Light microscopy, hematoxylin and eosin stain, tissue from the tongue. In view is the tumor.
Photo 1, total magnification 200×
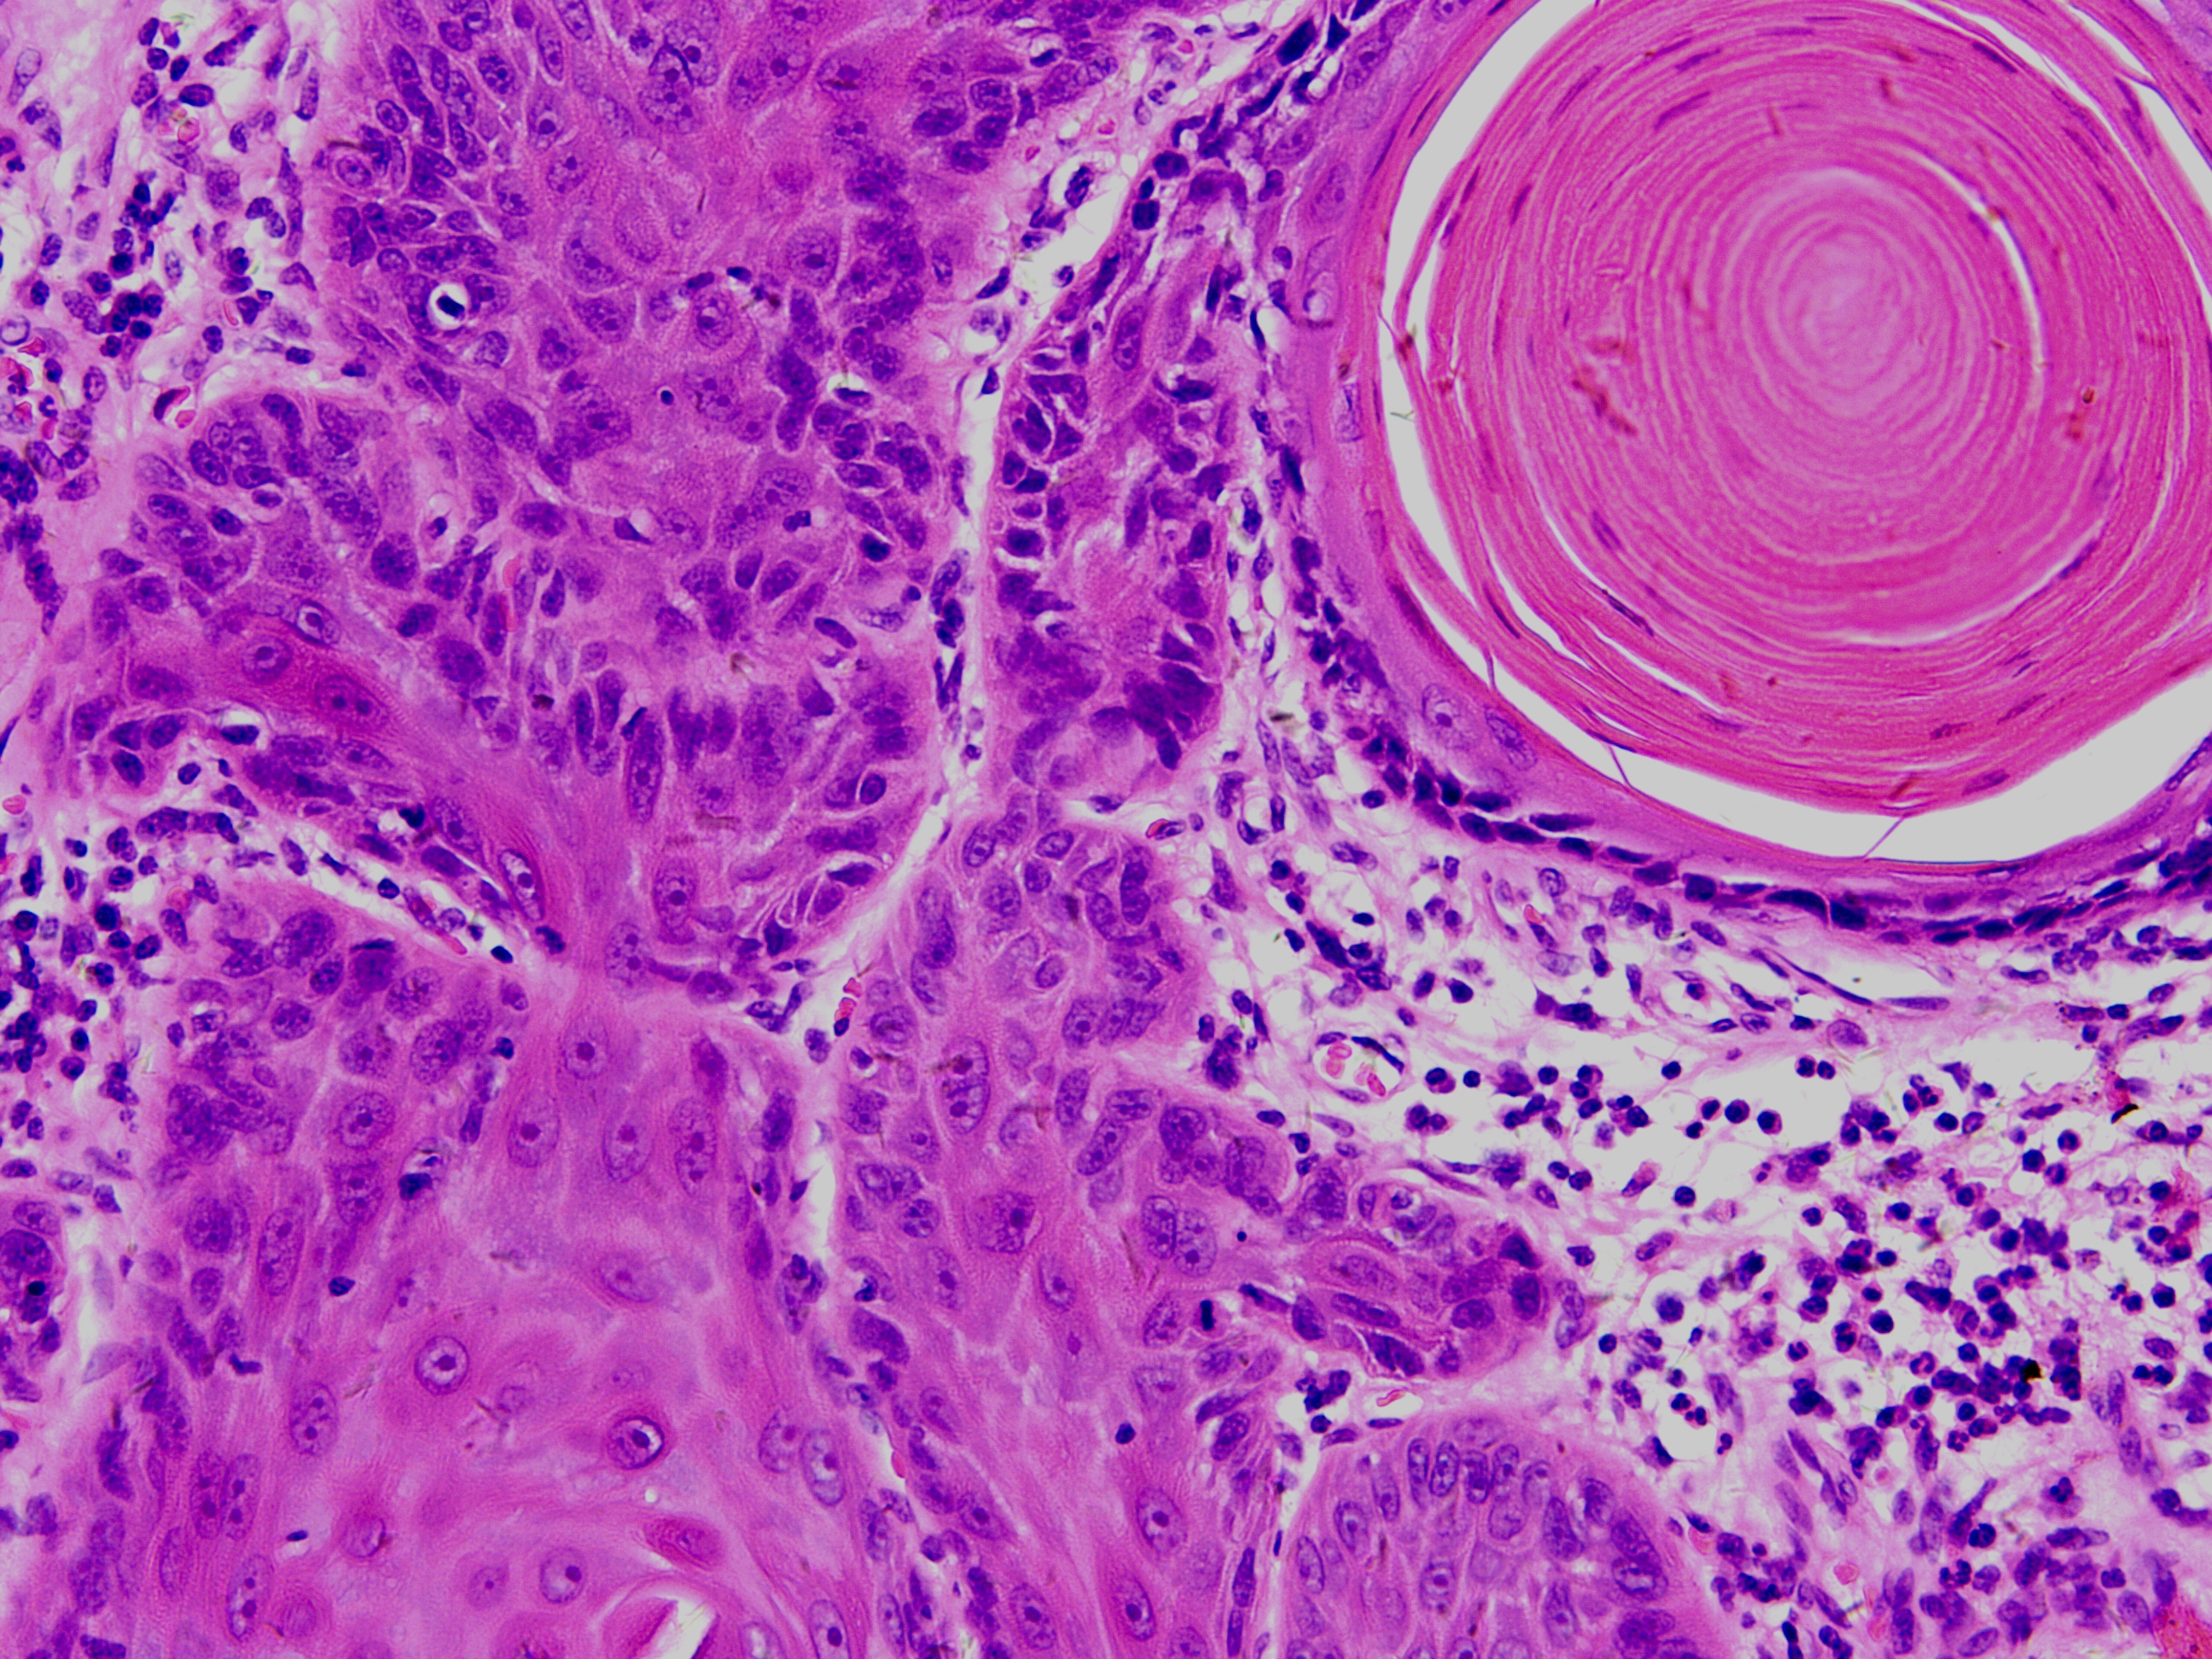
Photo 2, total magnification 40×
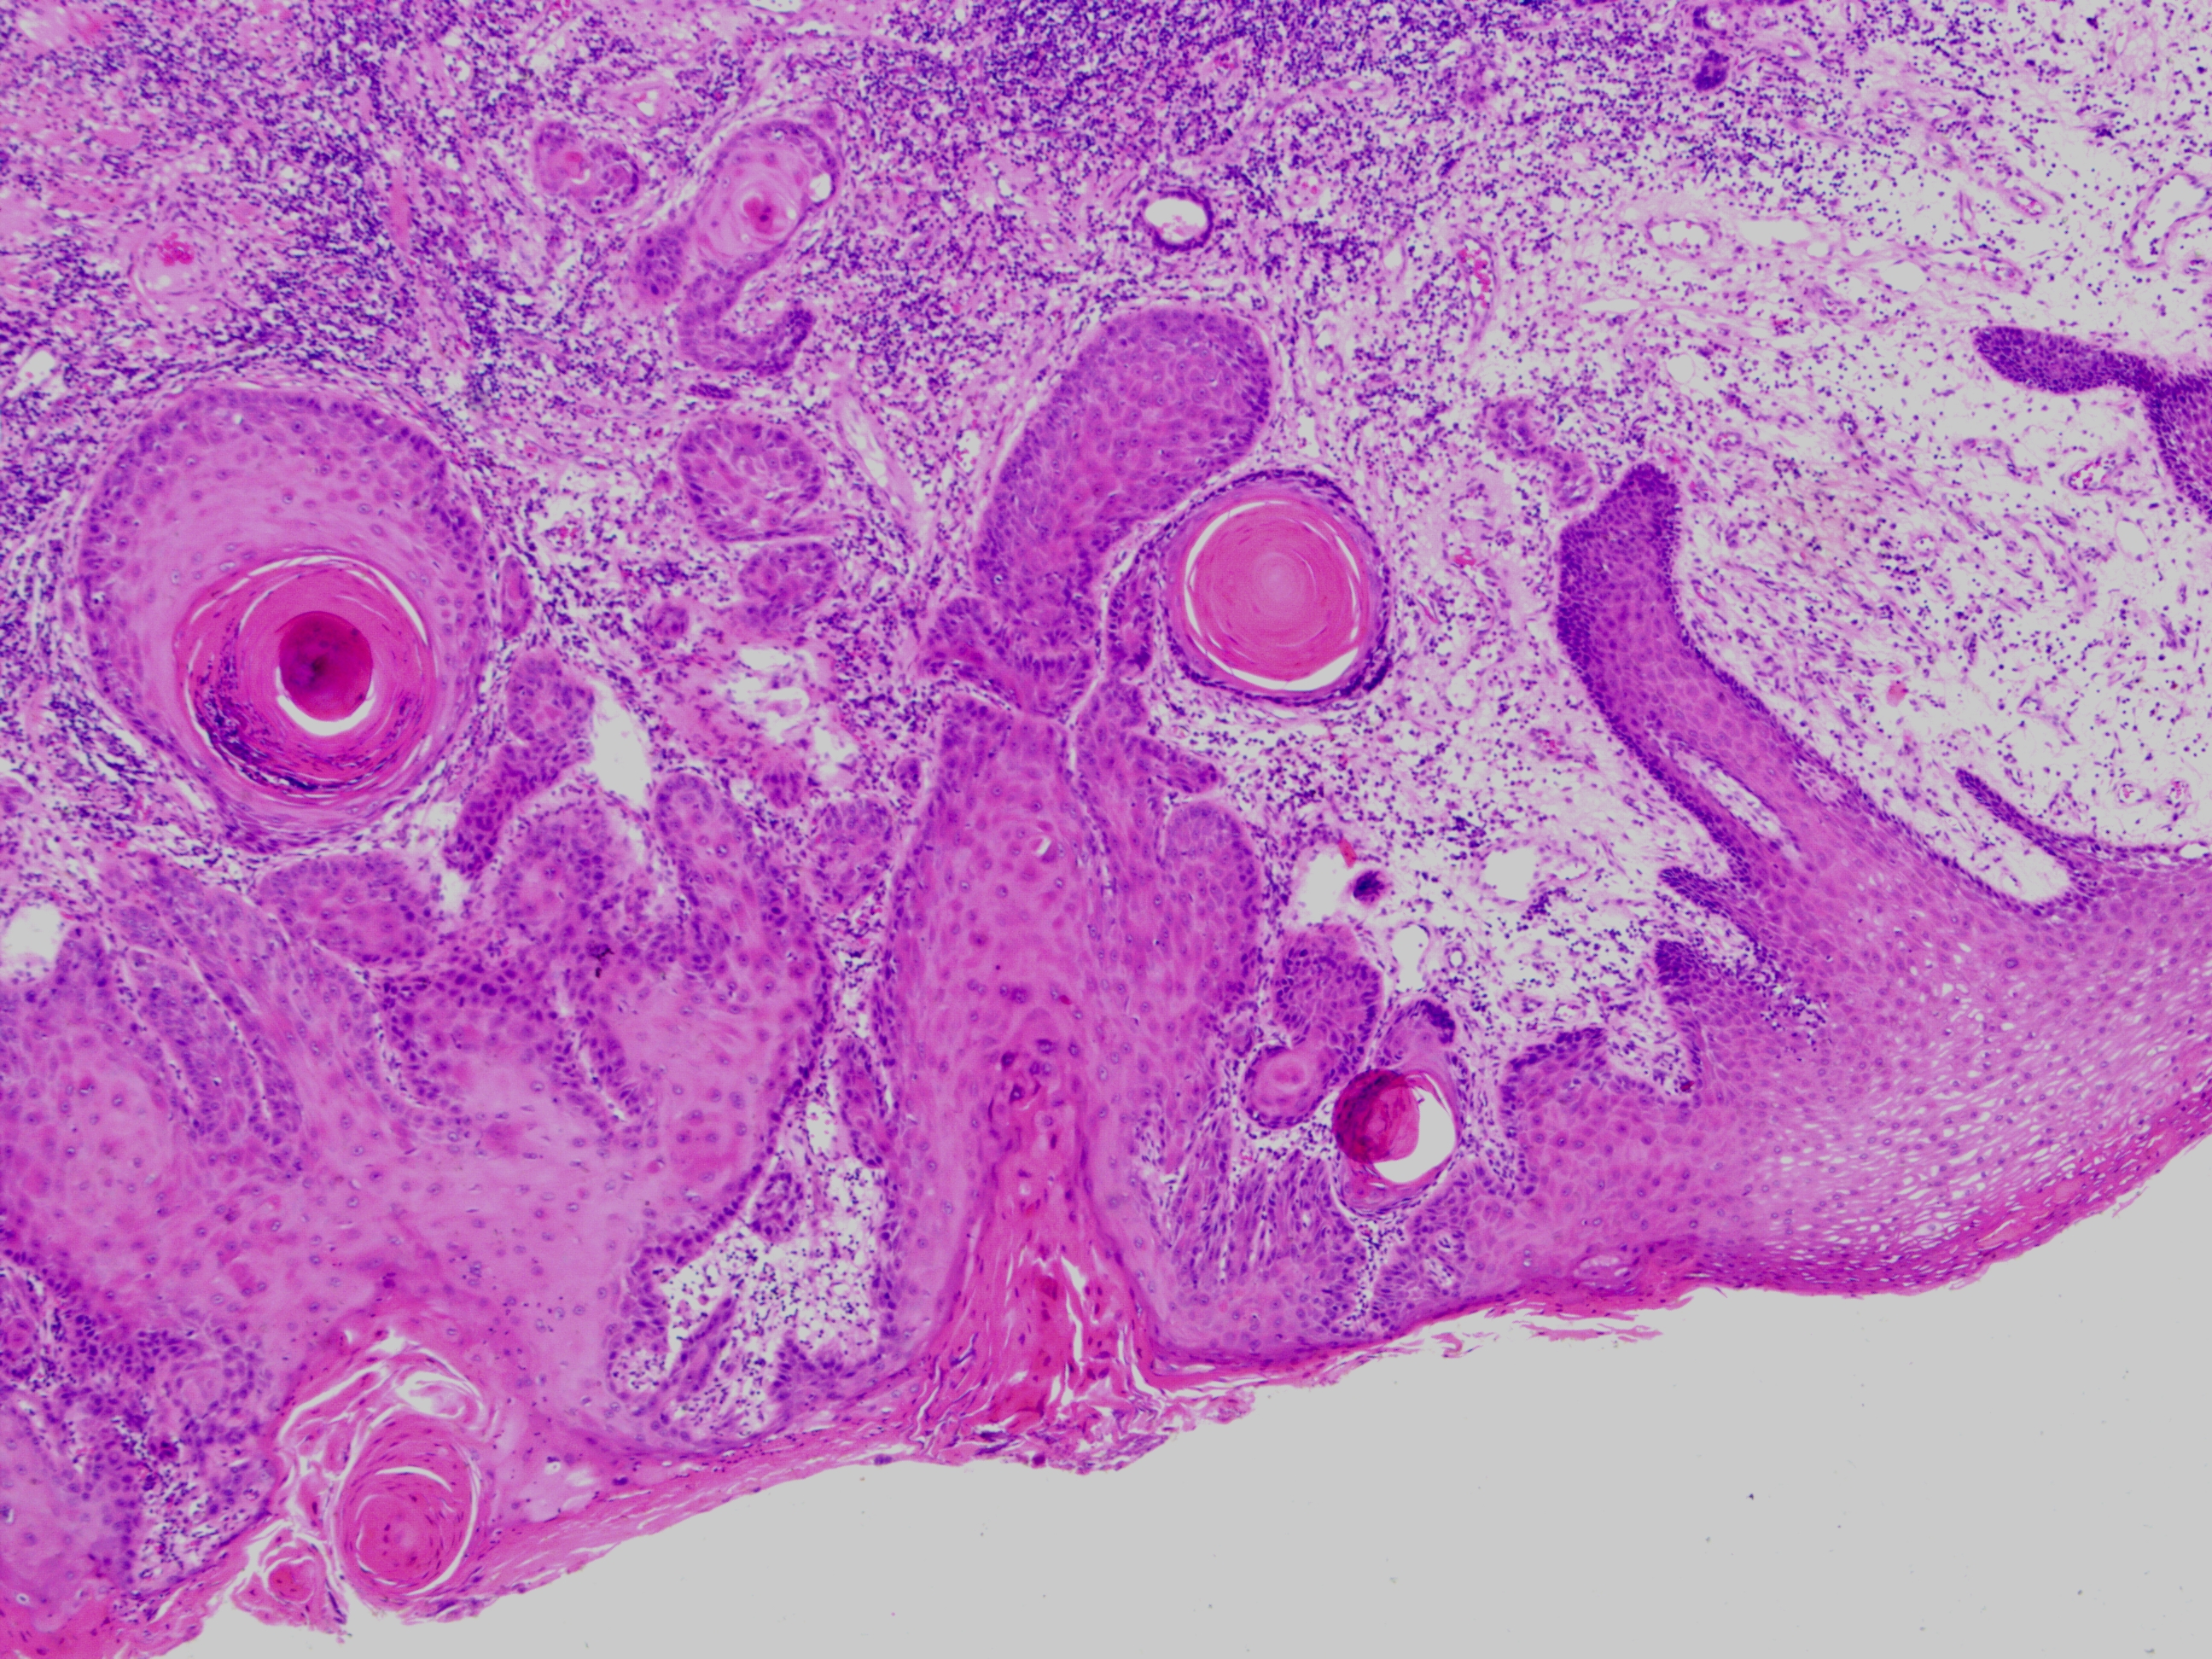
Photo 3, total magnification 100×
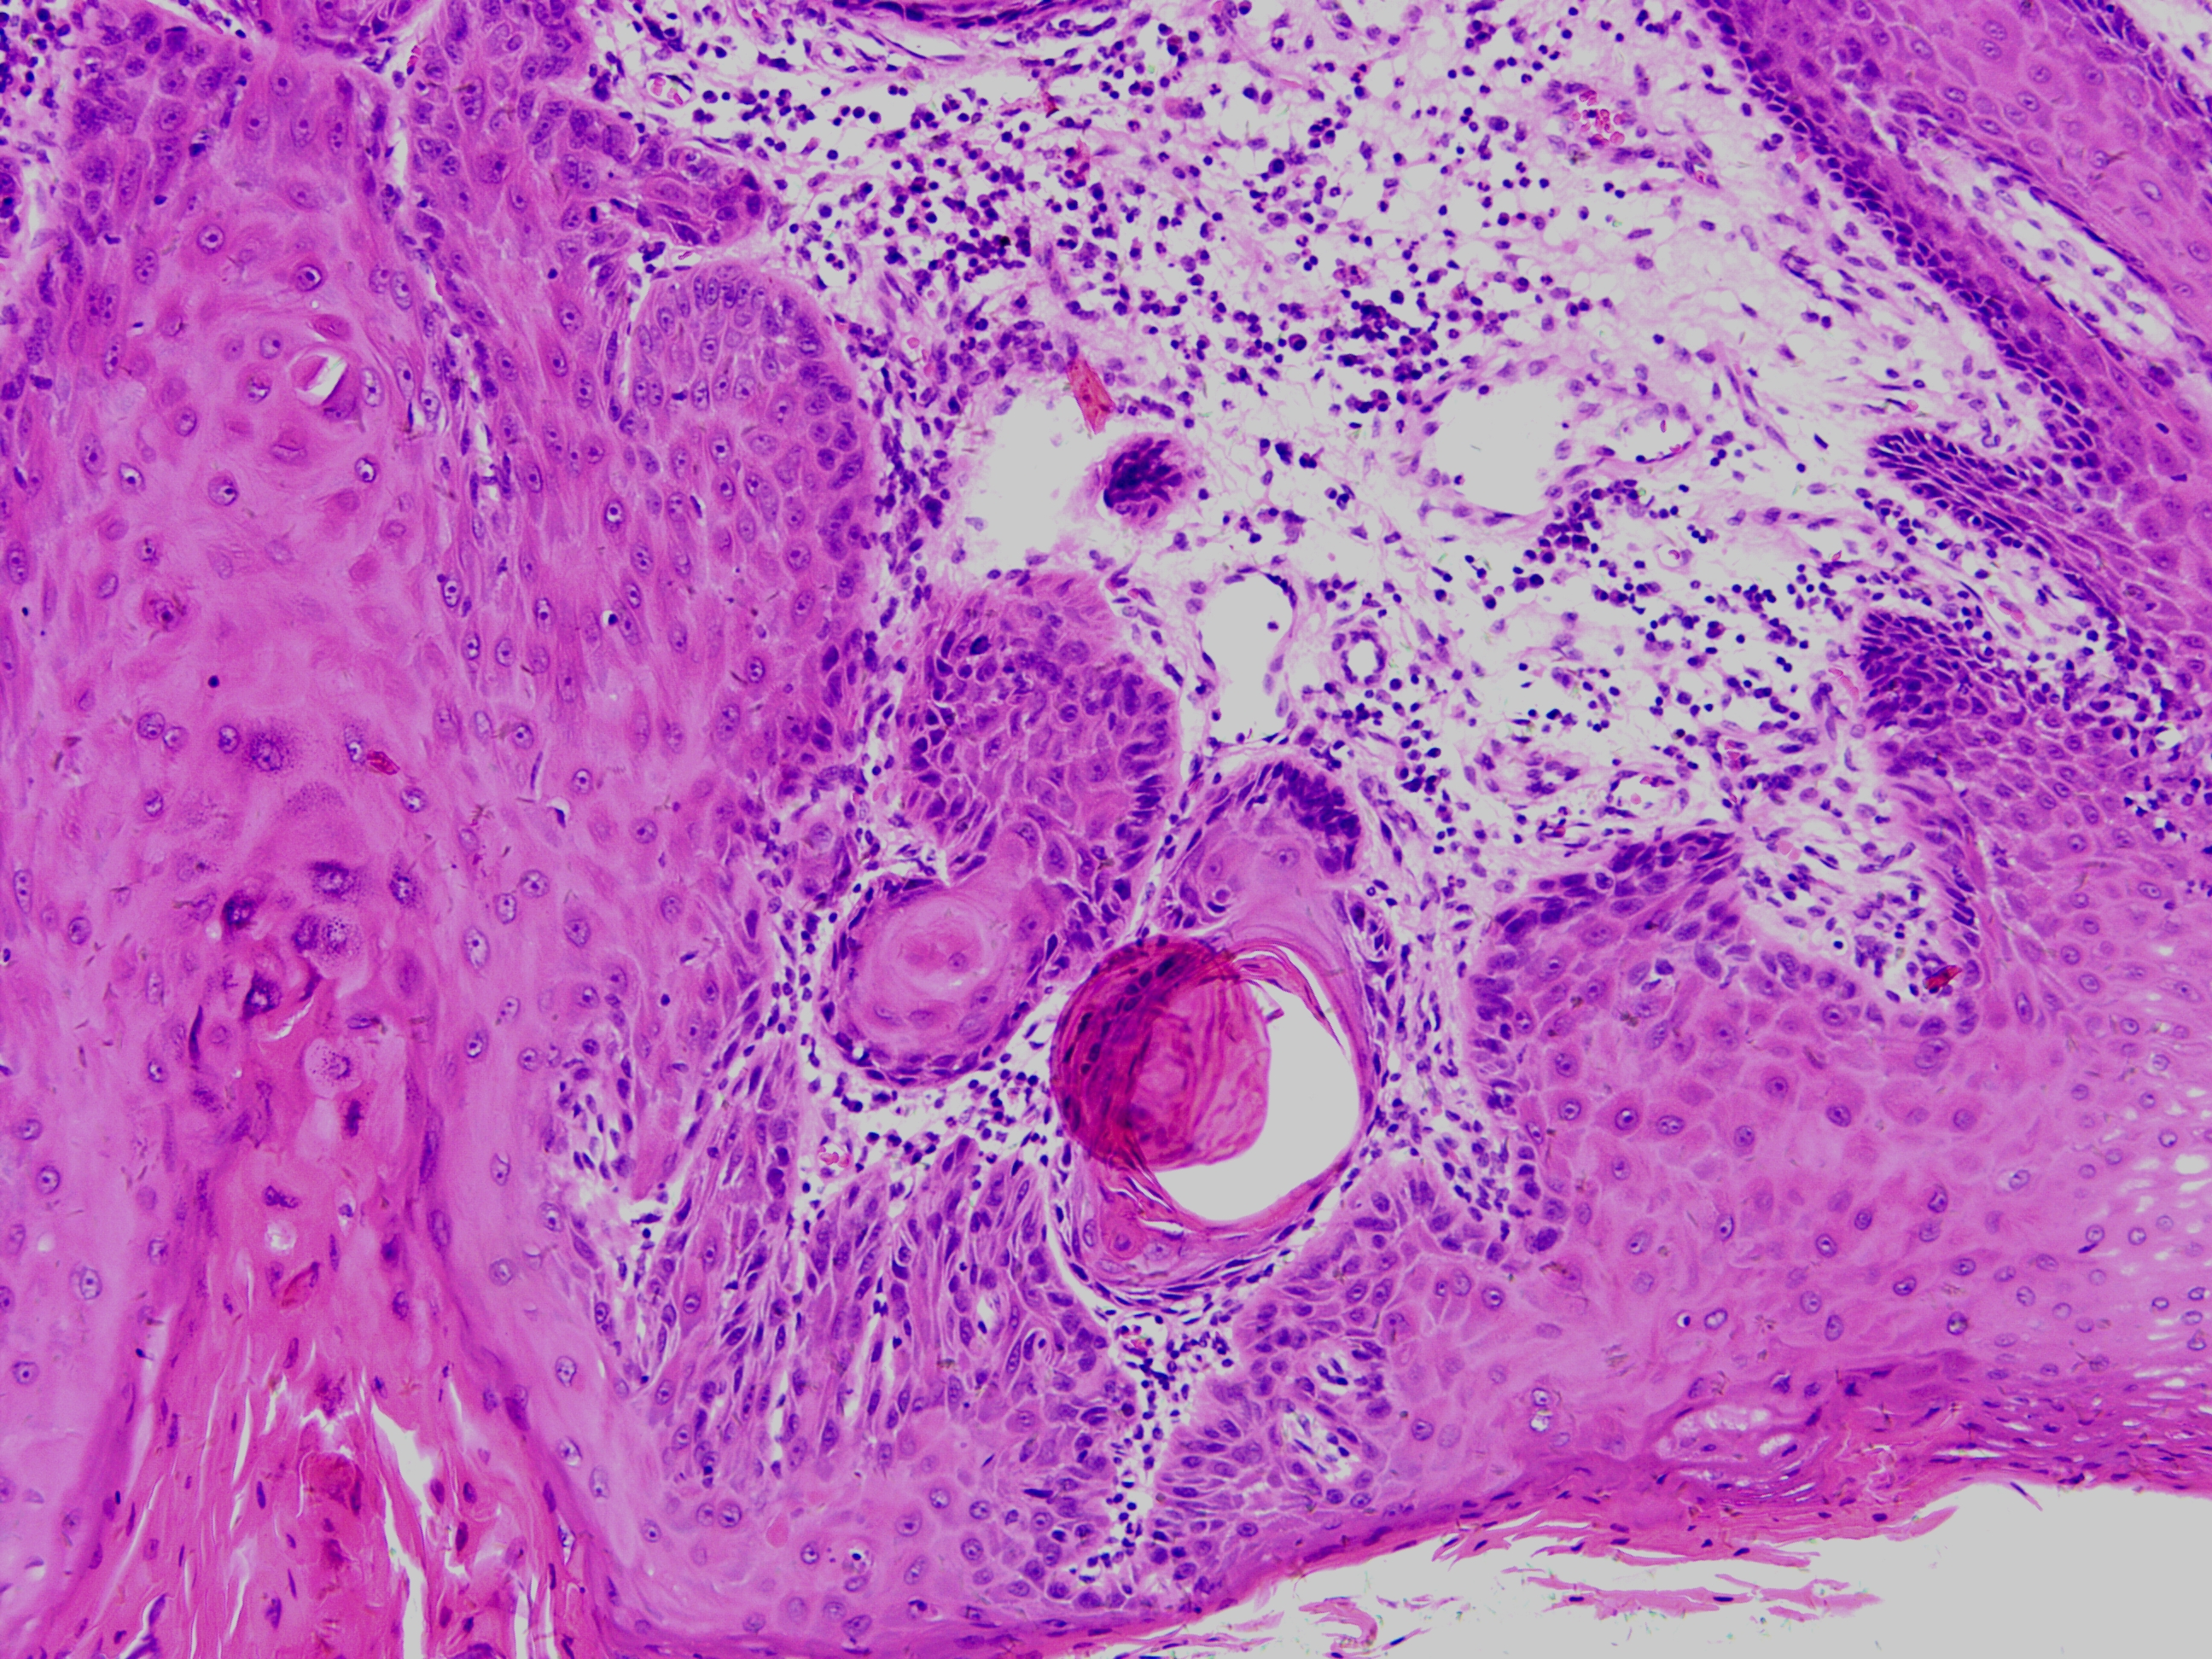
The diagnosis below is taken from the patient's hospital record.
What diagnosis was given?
Squamous cell carcinoma.